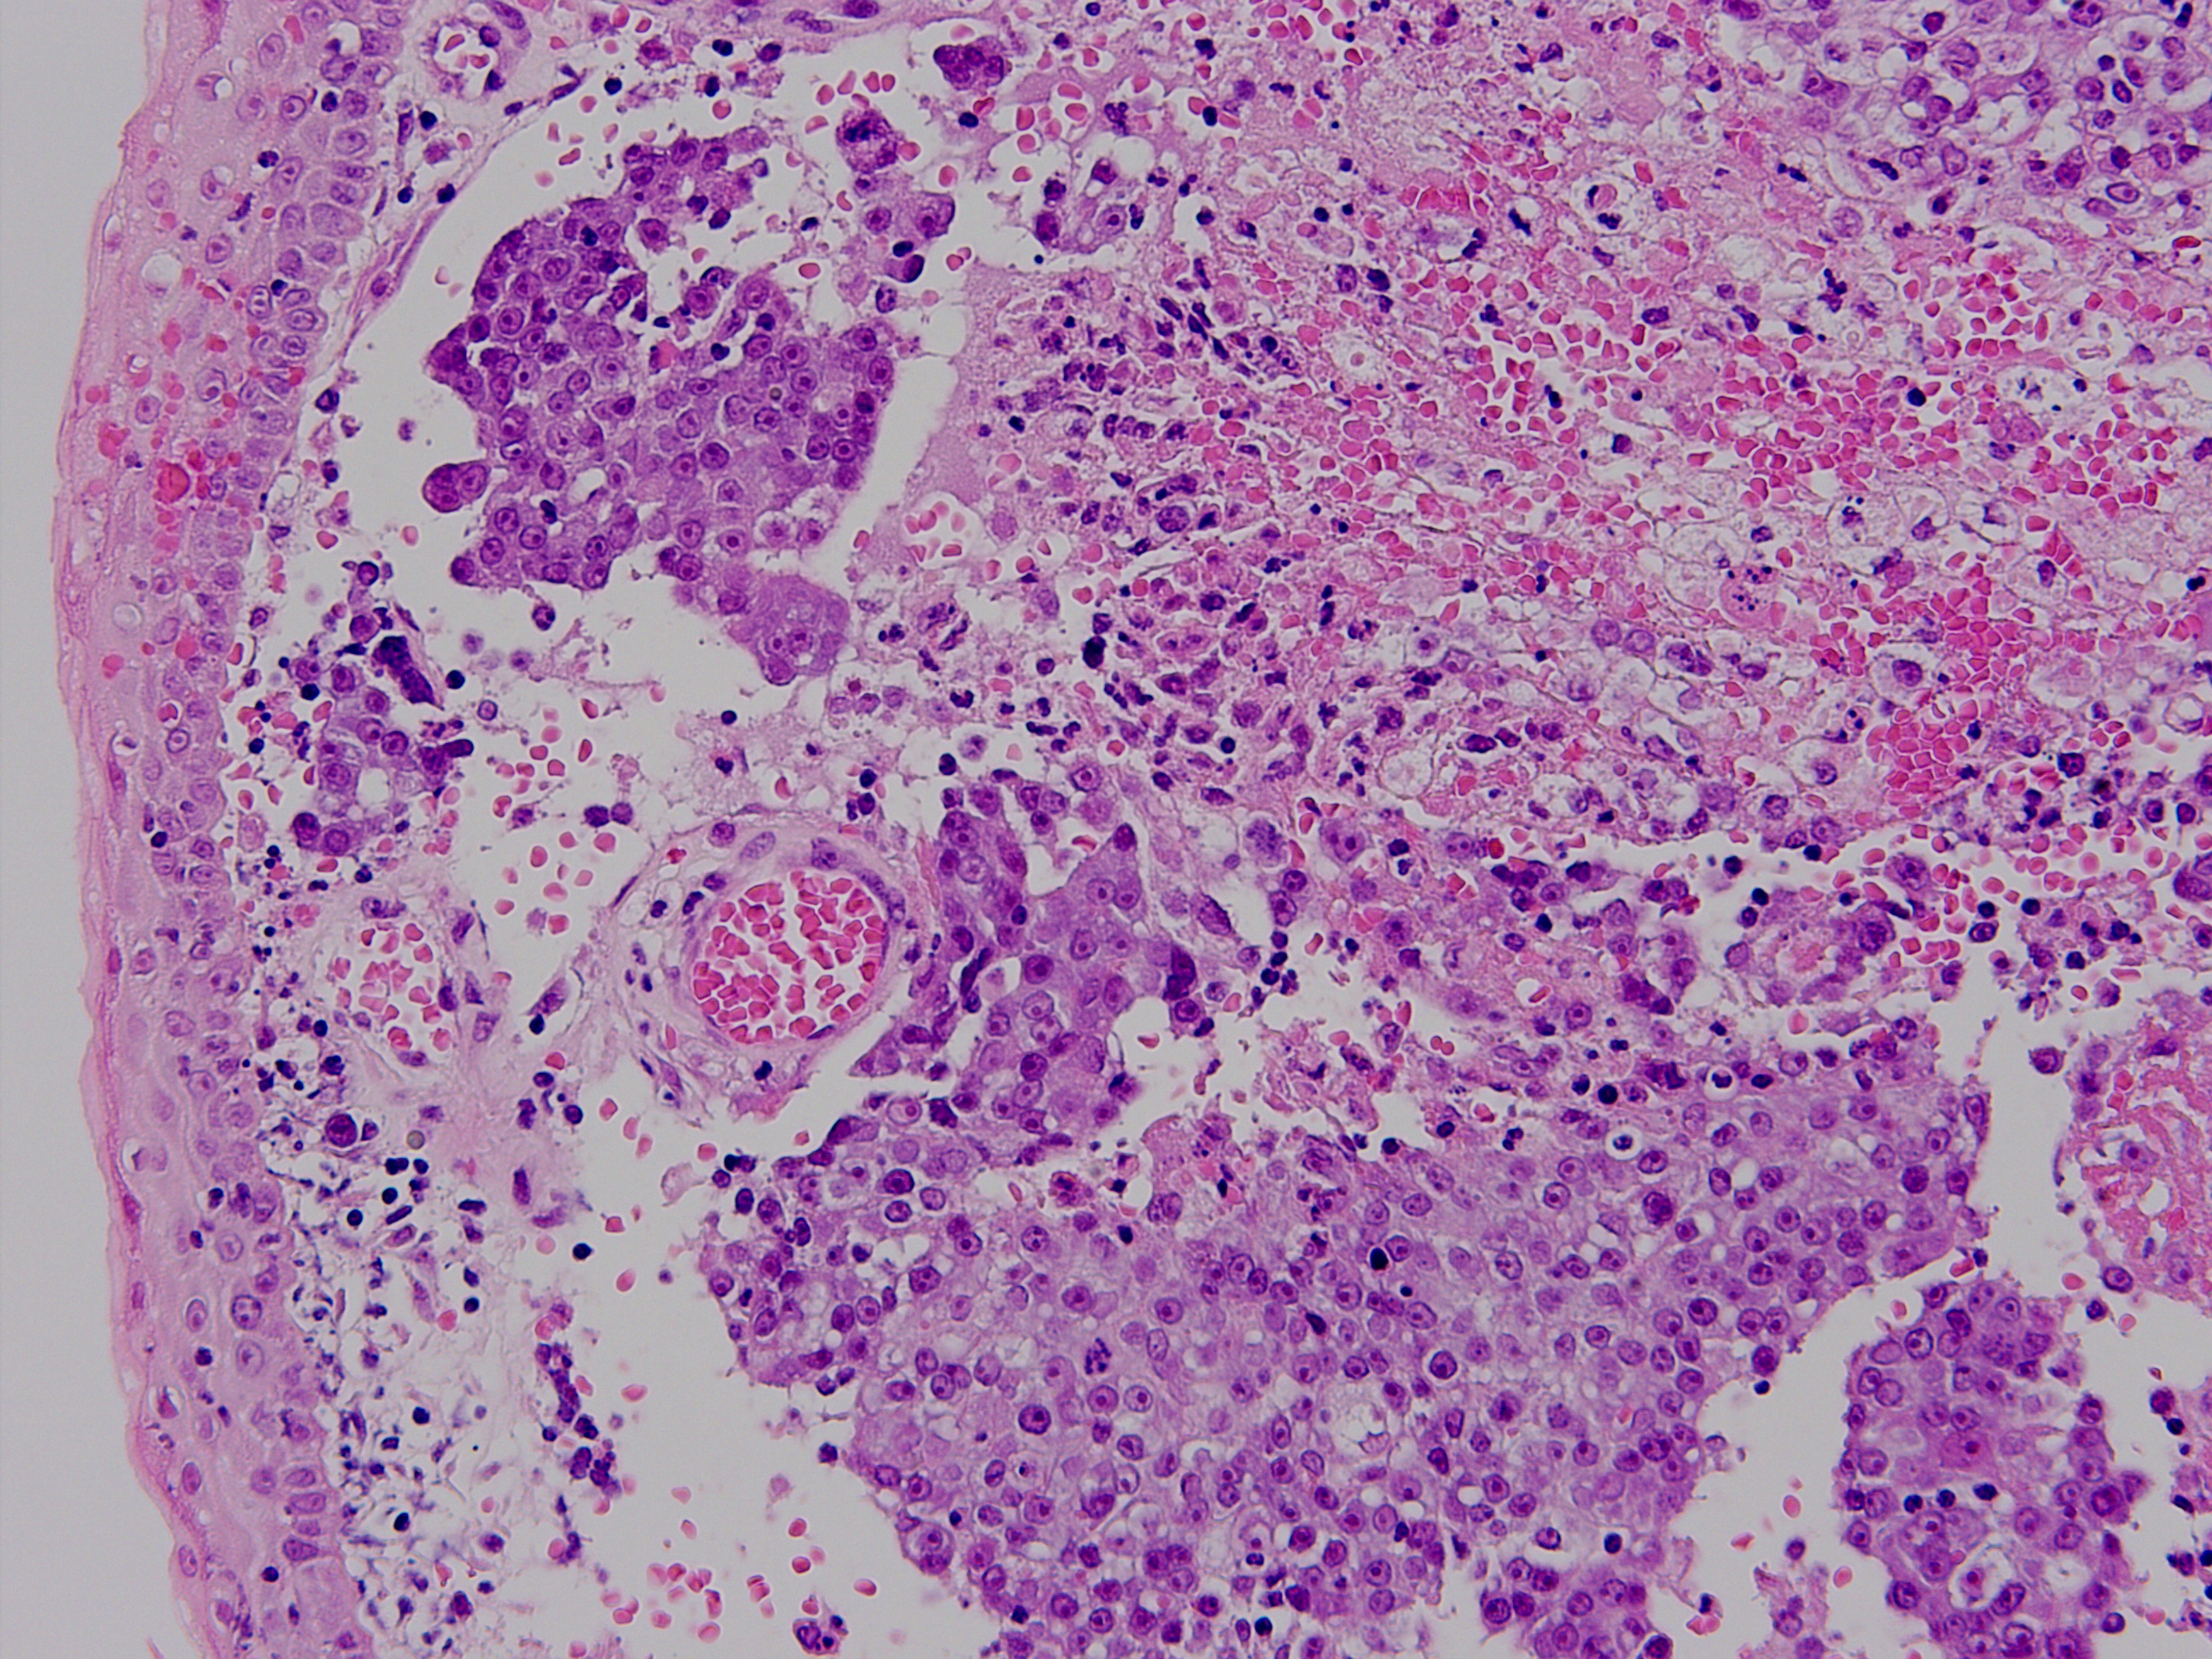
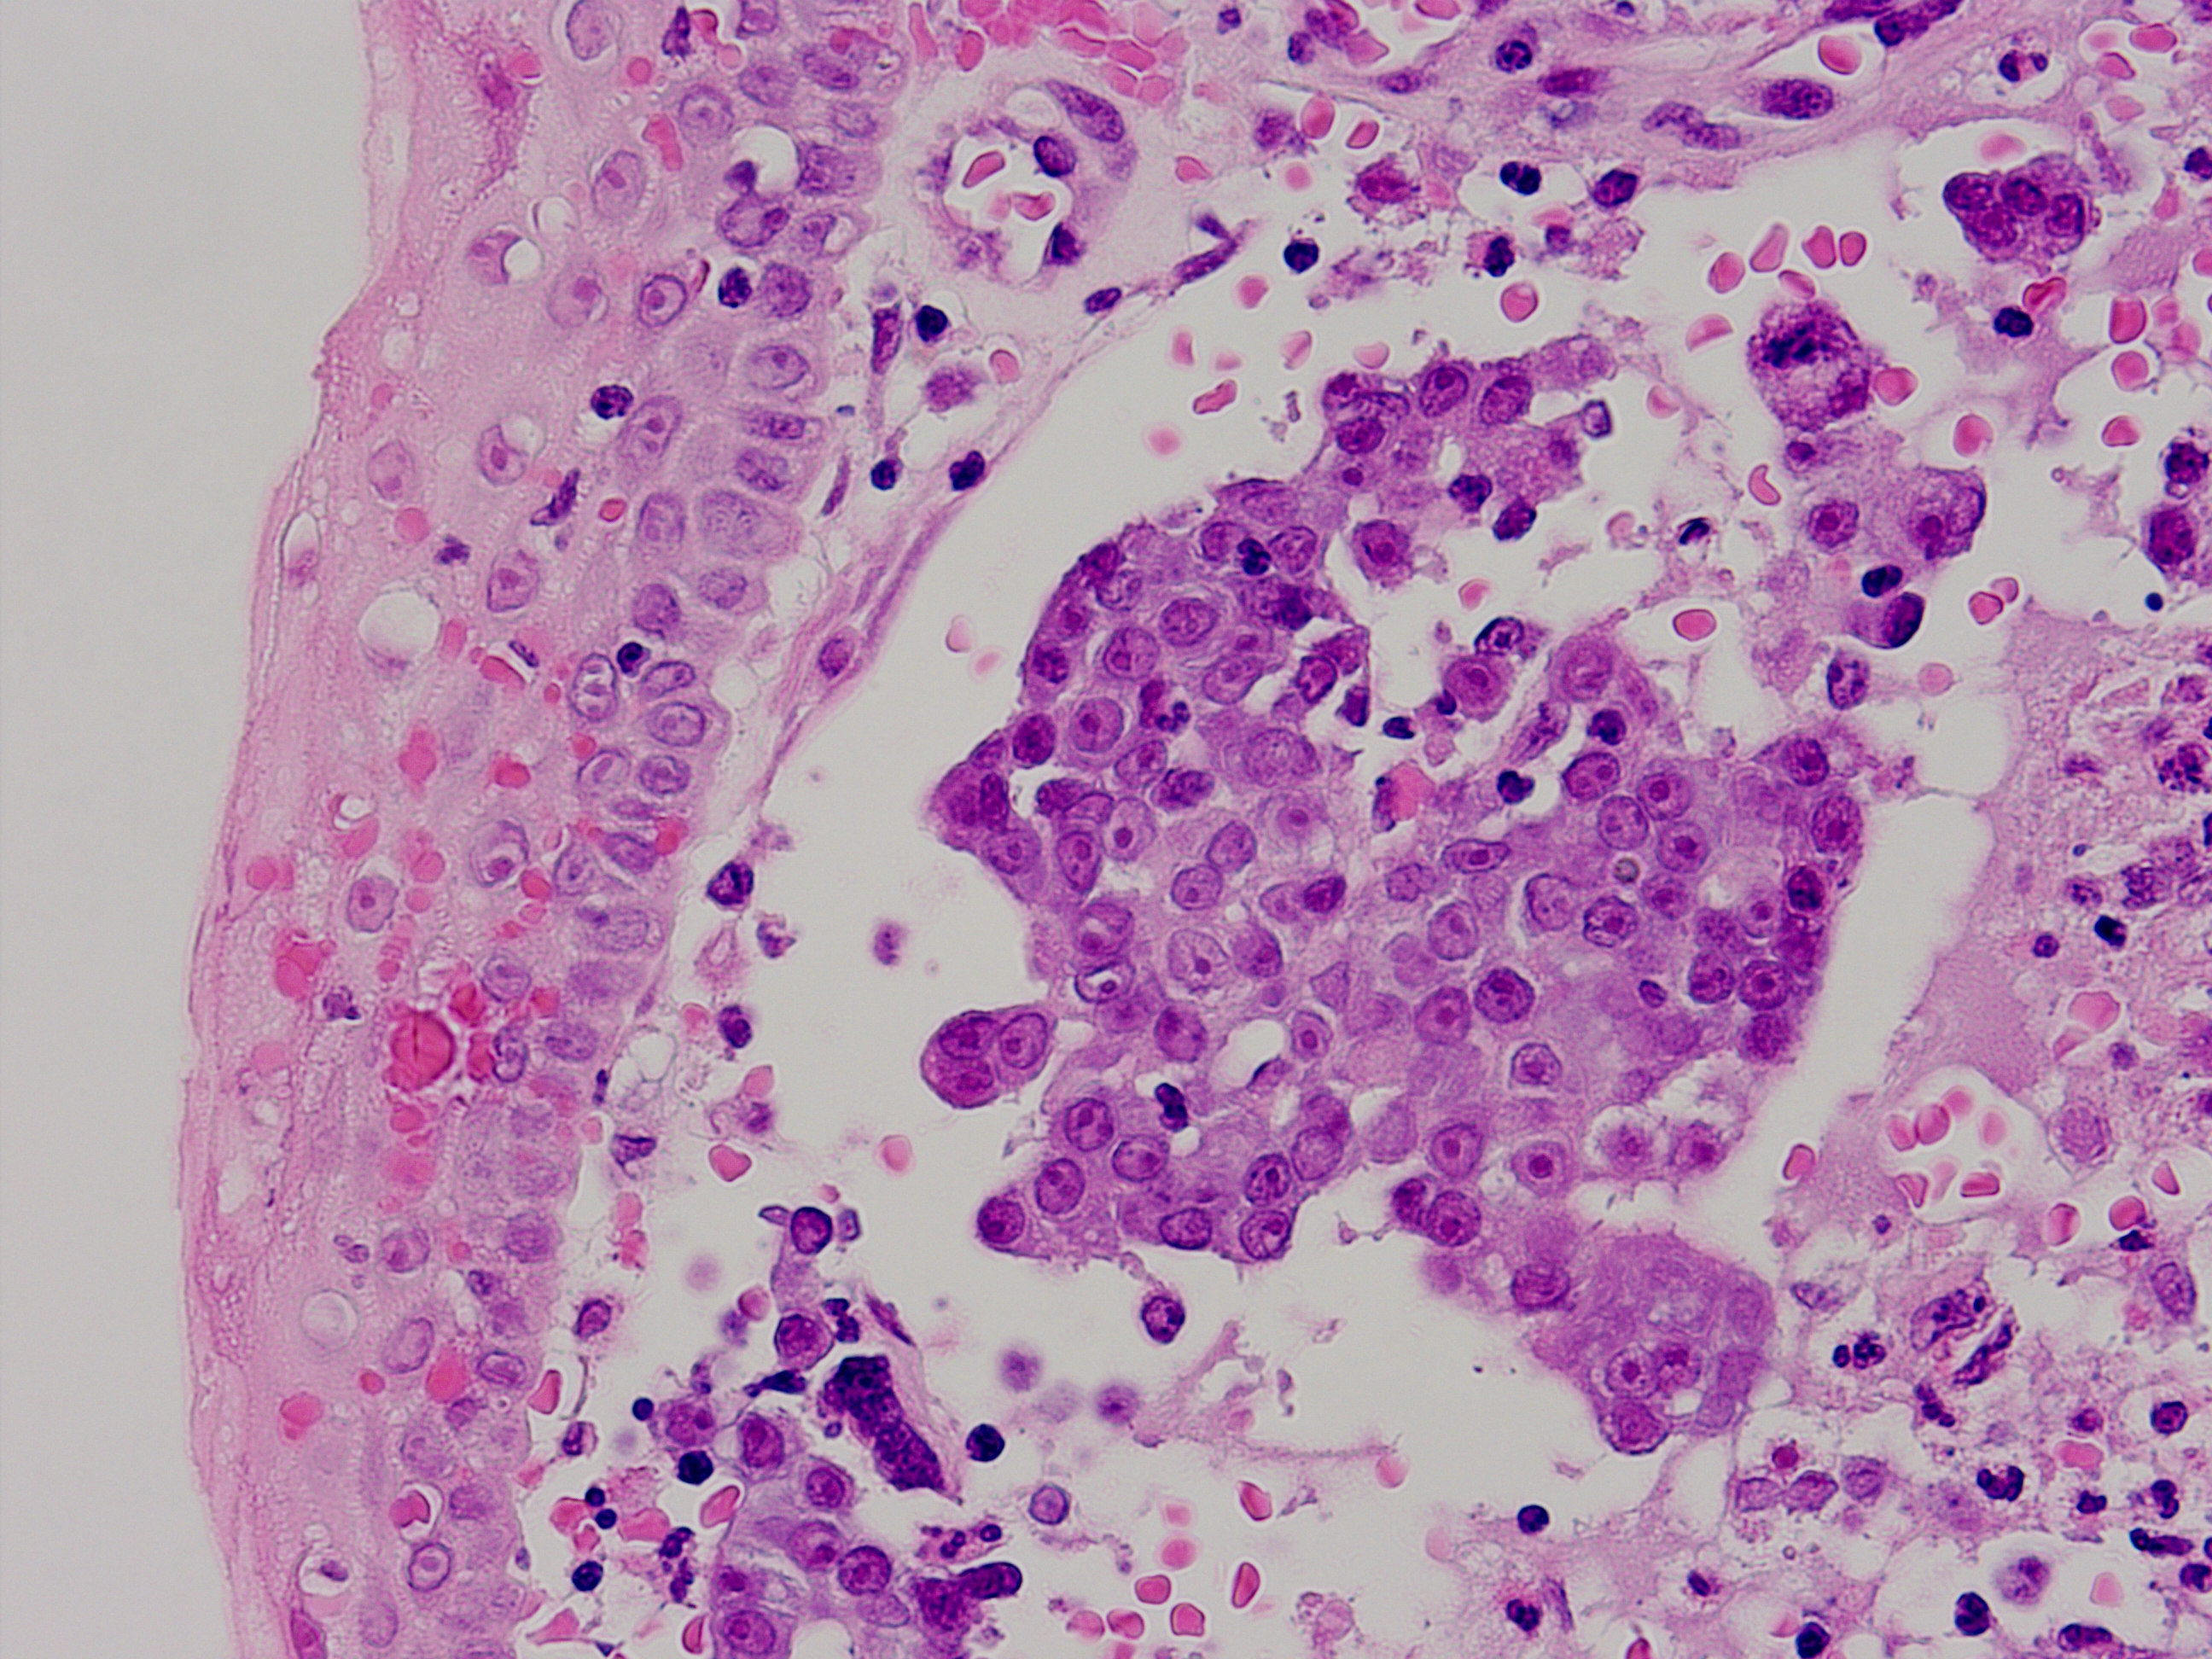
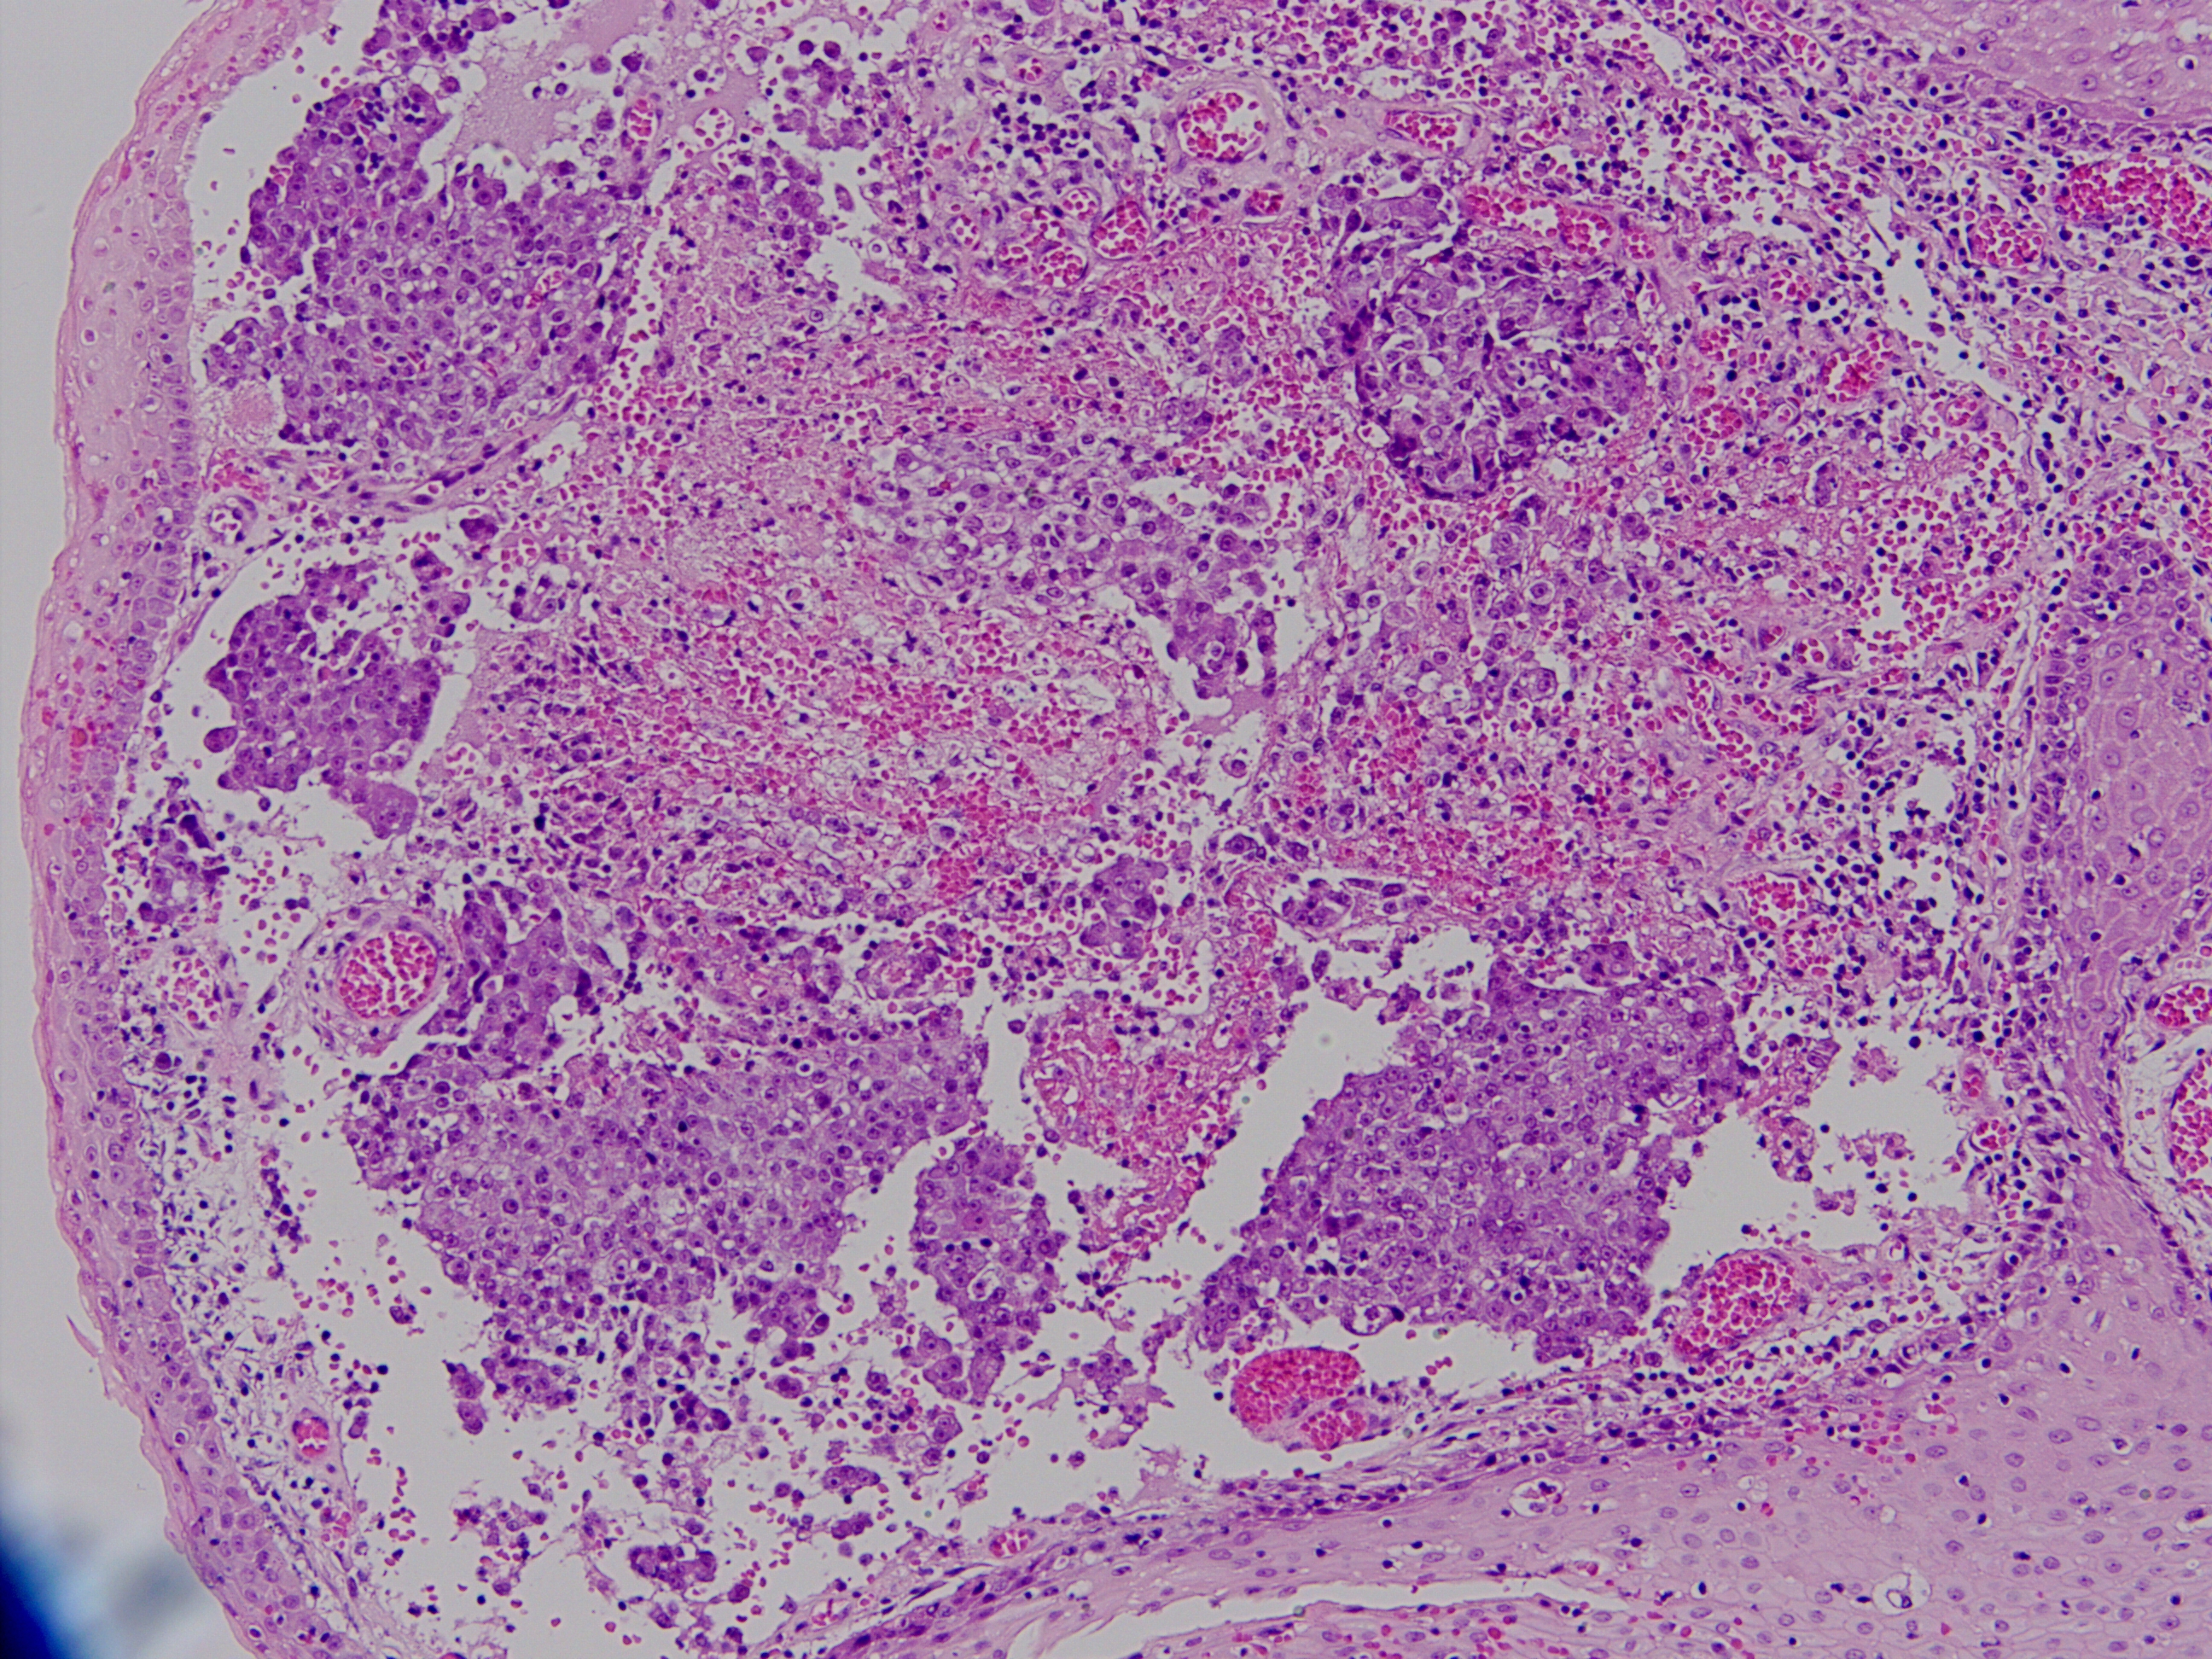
H&E section from the gingiva or jaw showing the lesion.
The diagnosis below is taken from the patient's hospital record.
Pathology gave a diagnosis of squamous cell carcinoma.